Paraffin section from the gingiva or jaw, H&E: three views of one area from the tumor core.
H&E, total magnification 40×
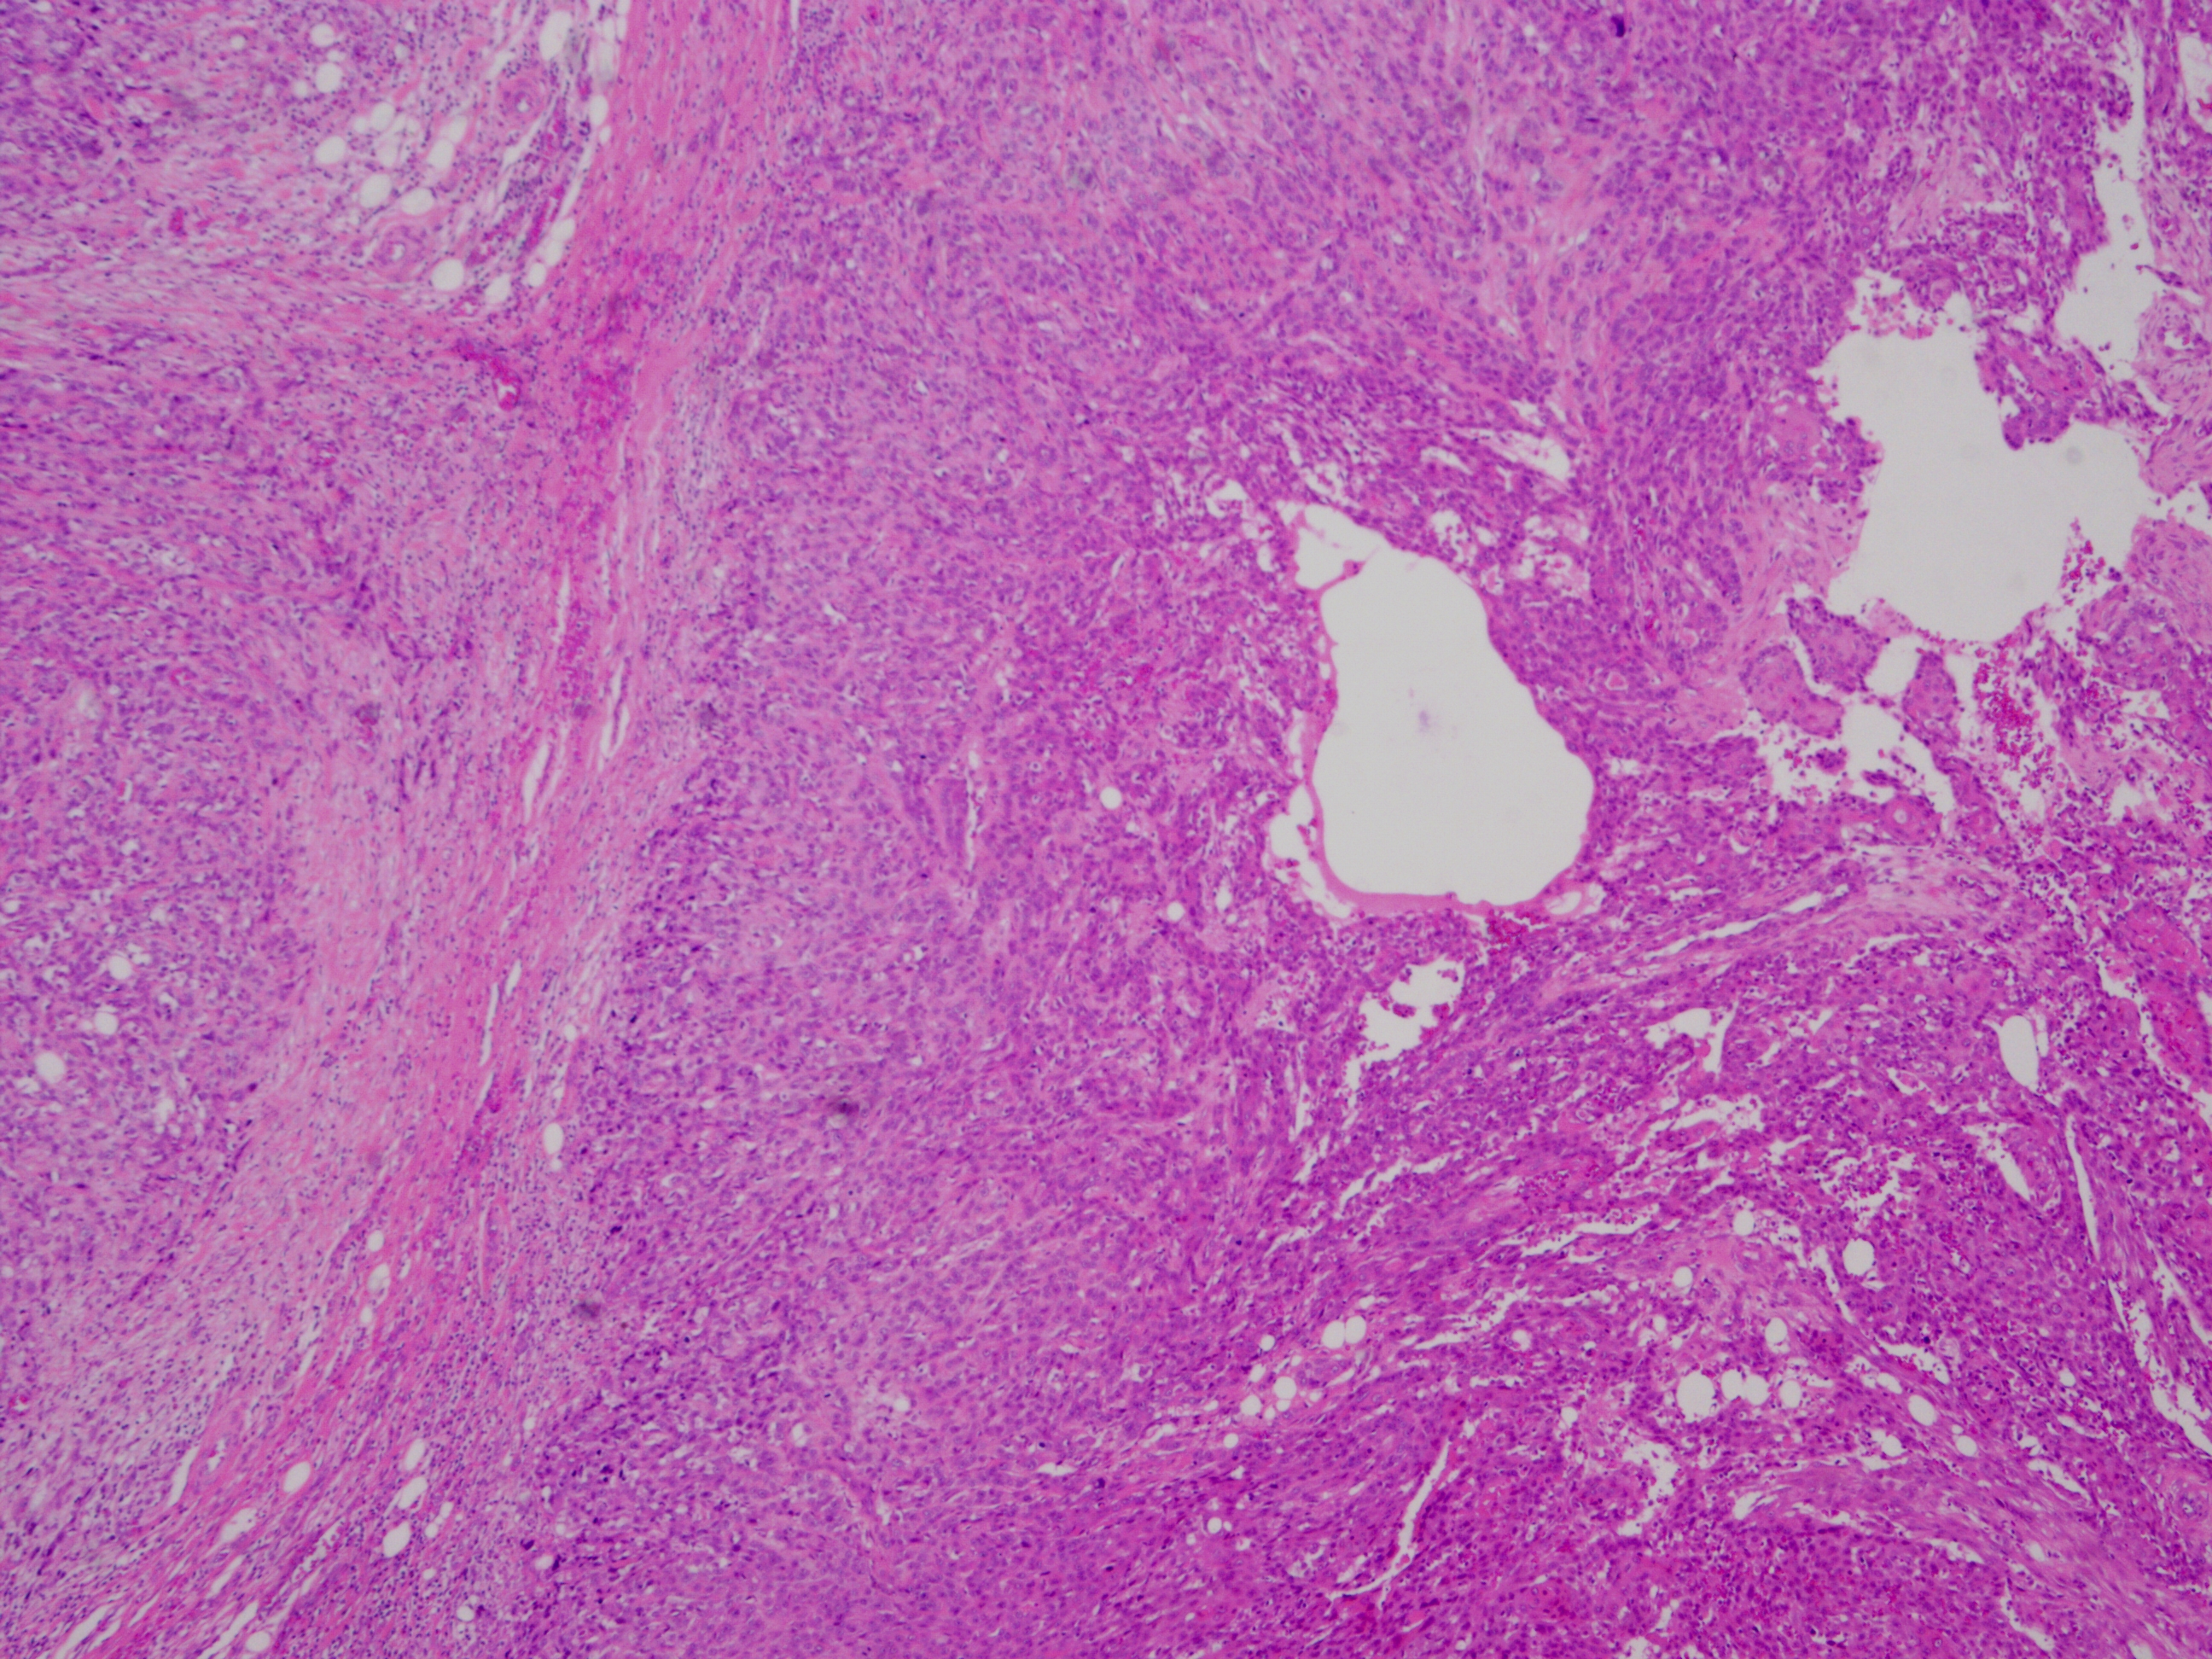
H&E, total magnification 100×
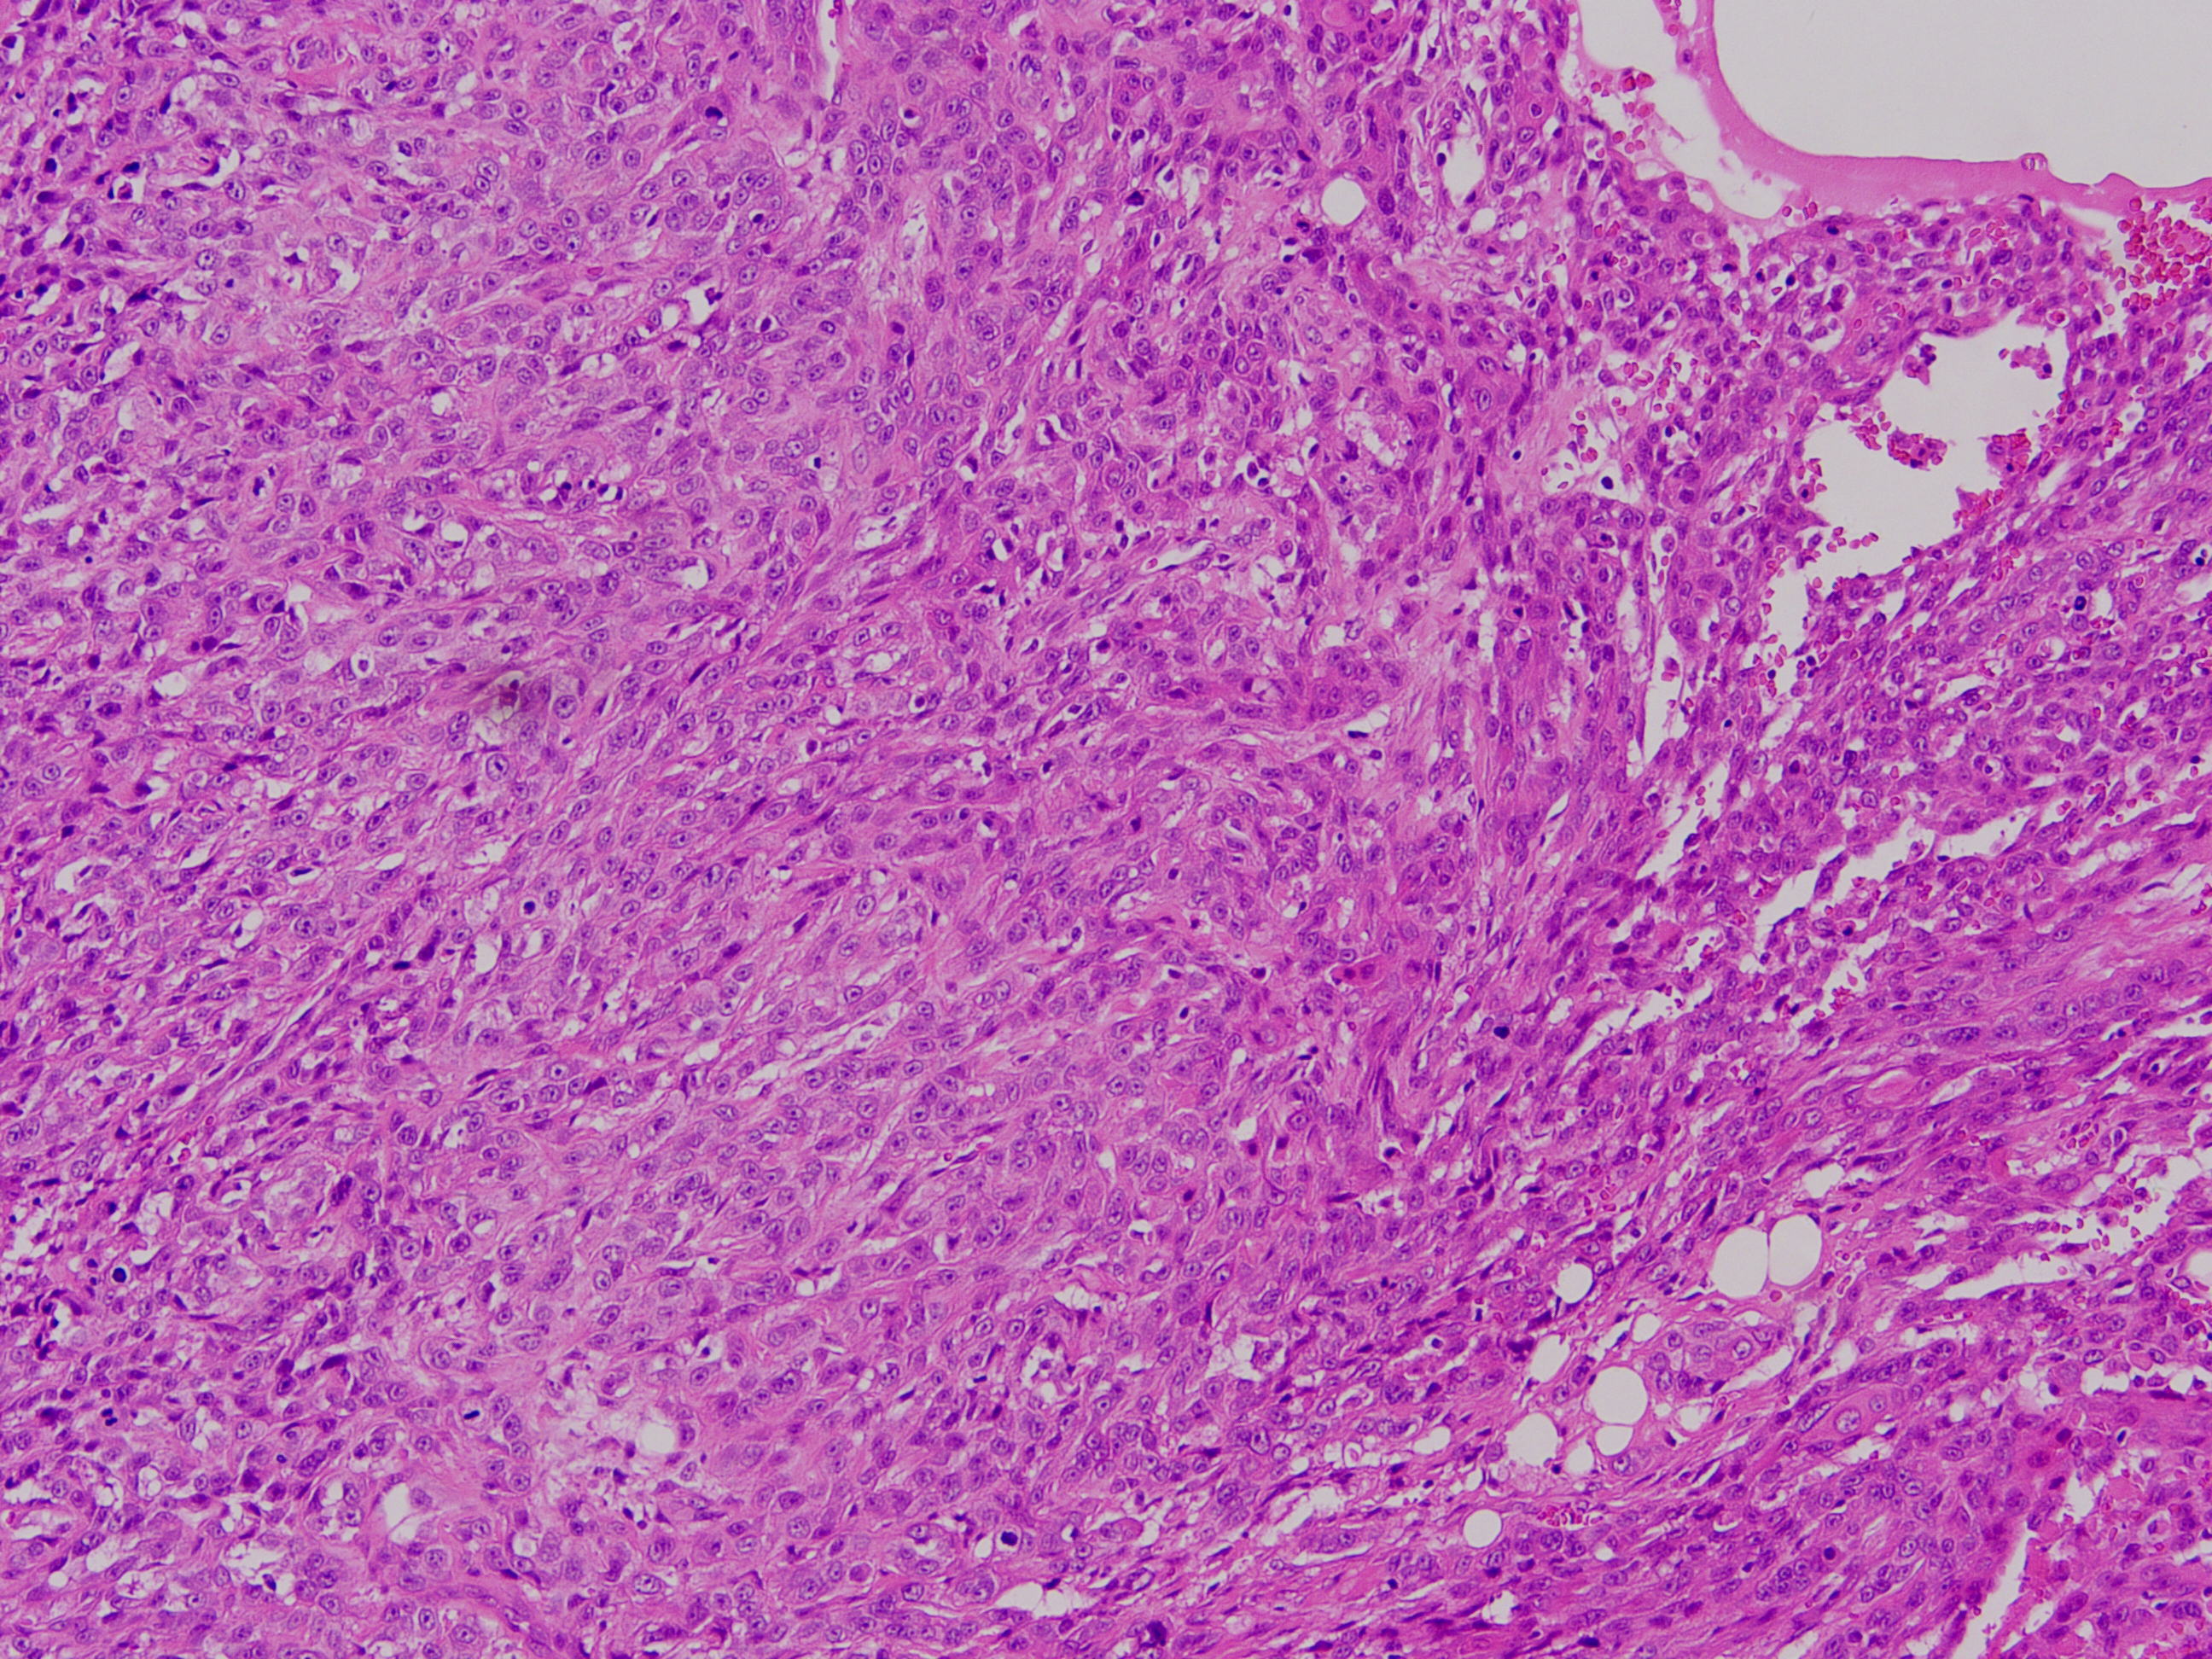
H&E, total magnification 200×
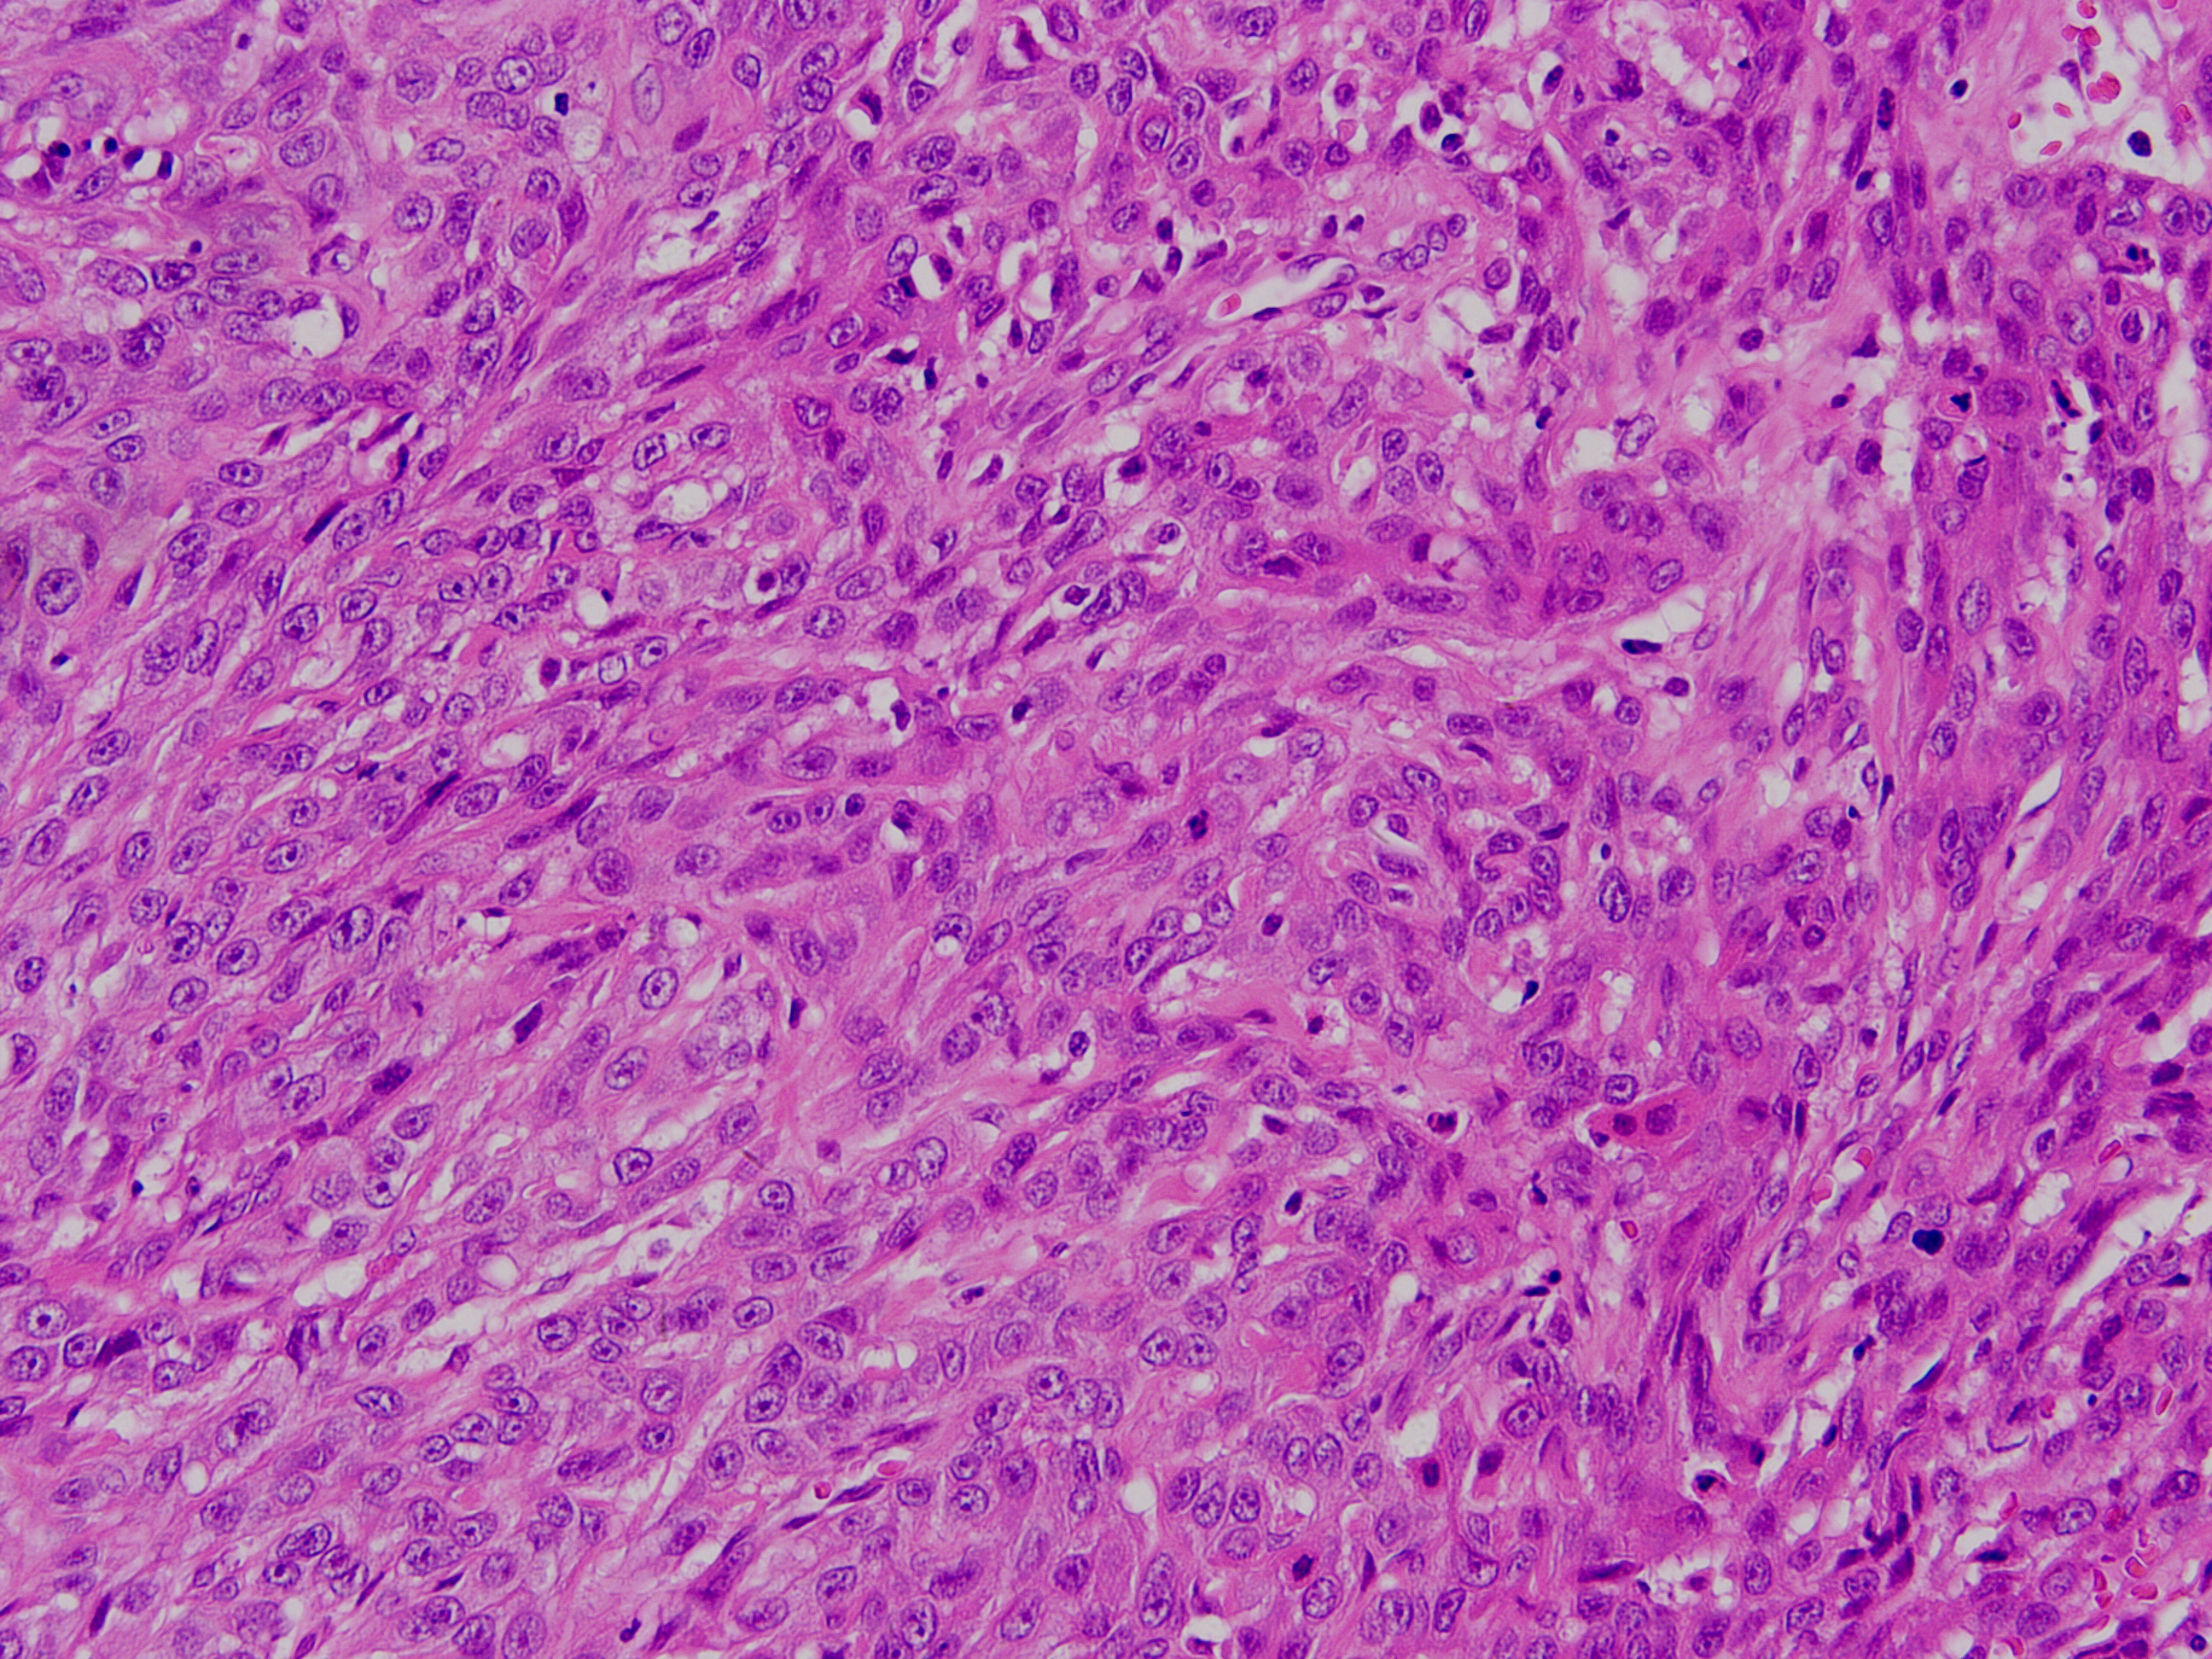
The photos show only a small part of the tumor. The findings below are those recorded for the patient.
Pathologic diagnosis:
Poorly differentiated squamous cell carcinoma (G3).
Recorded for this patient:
The record does not list perineural invasion, vascular invasion or metastasis to head and neck lymph nodes. The surgical margin was recorded as clear of tumor.